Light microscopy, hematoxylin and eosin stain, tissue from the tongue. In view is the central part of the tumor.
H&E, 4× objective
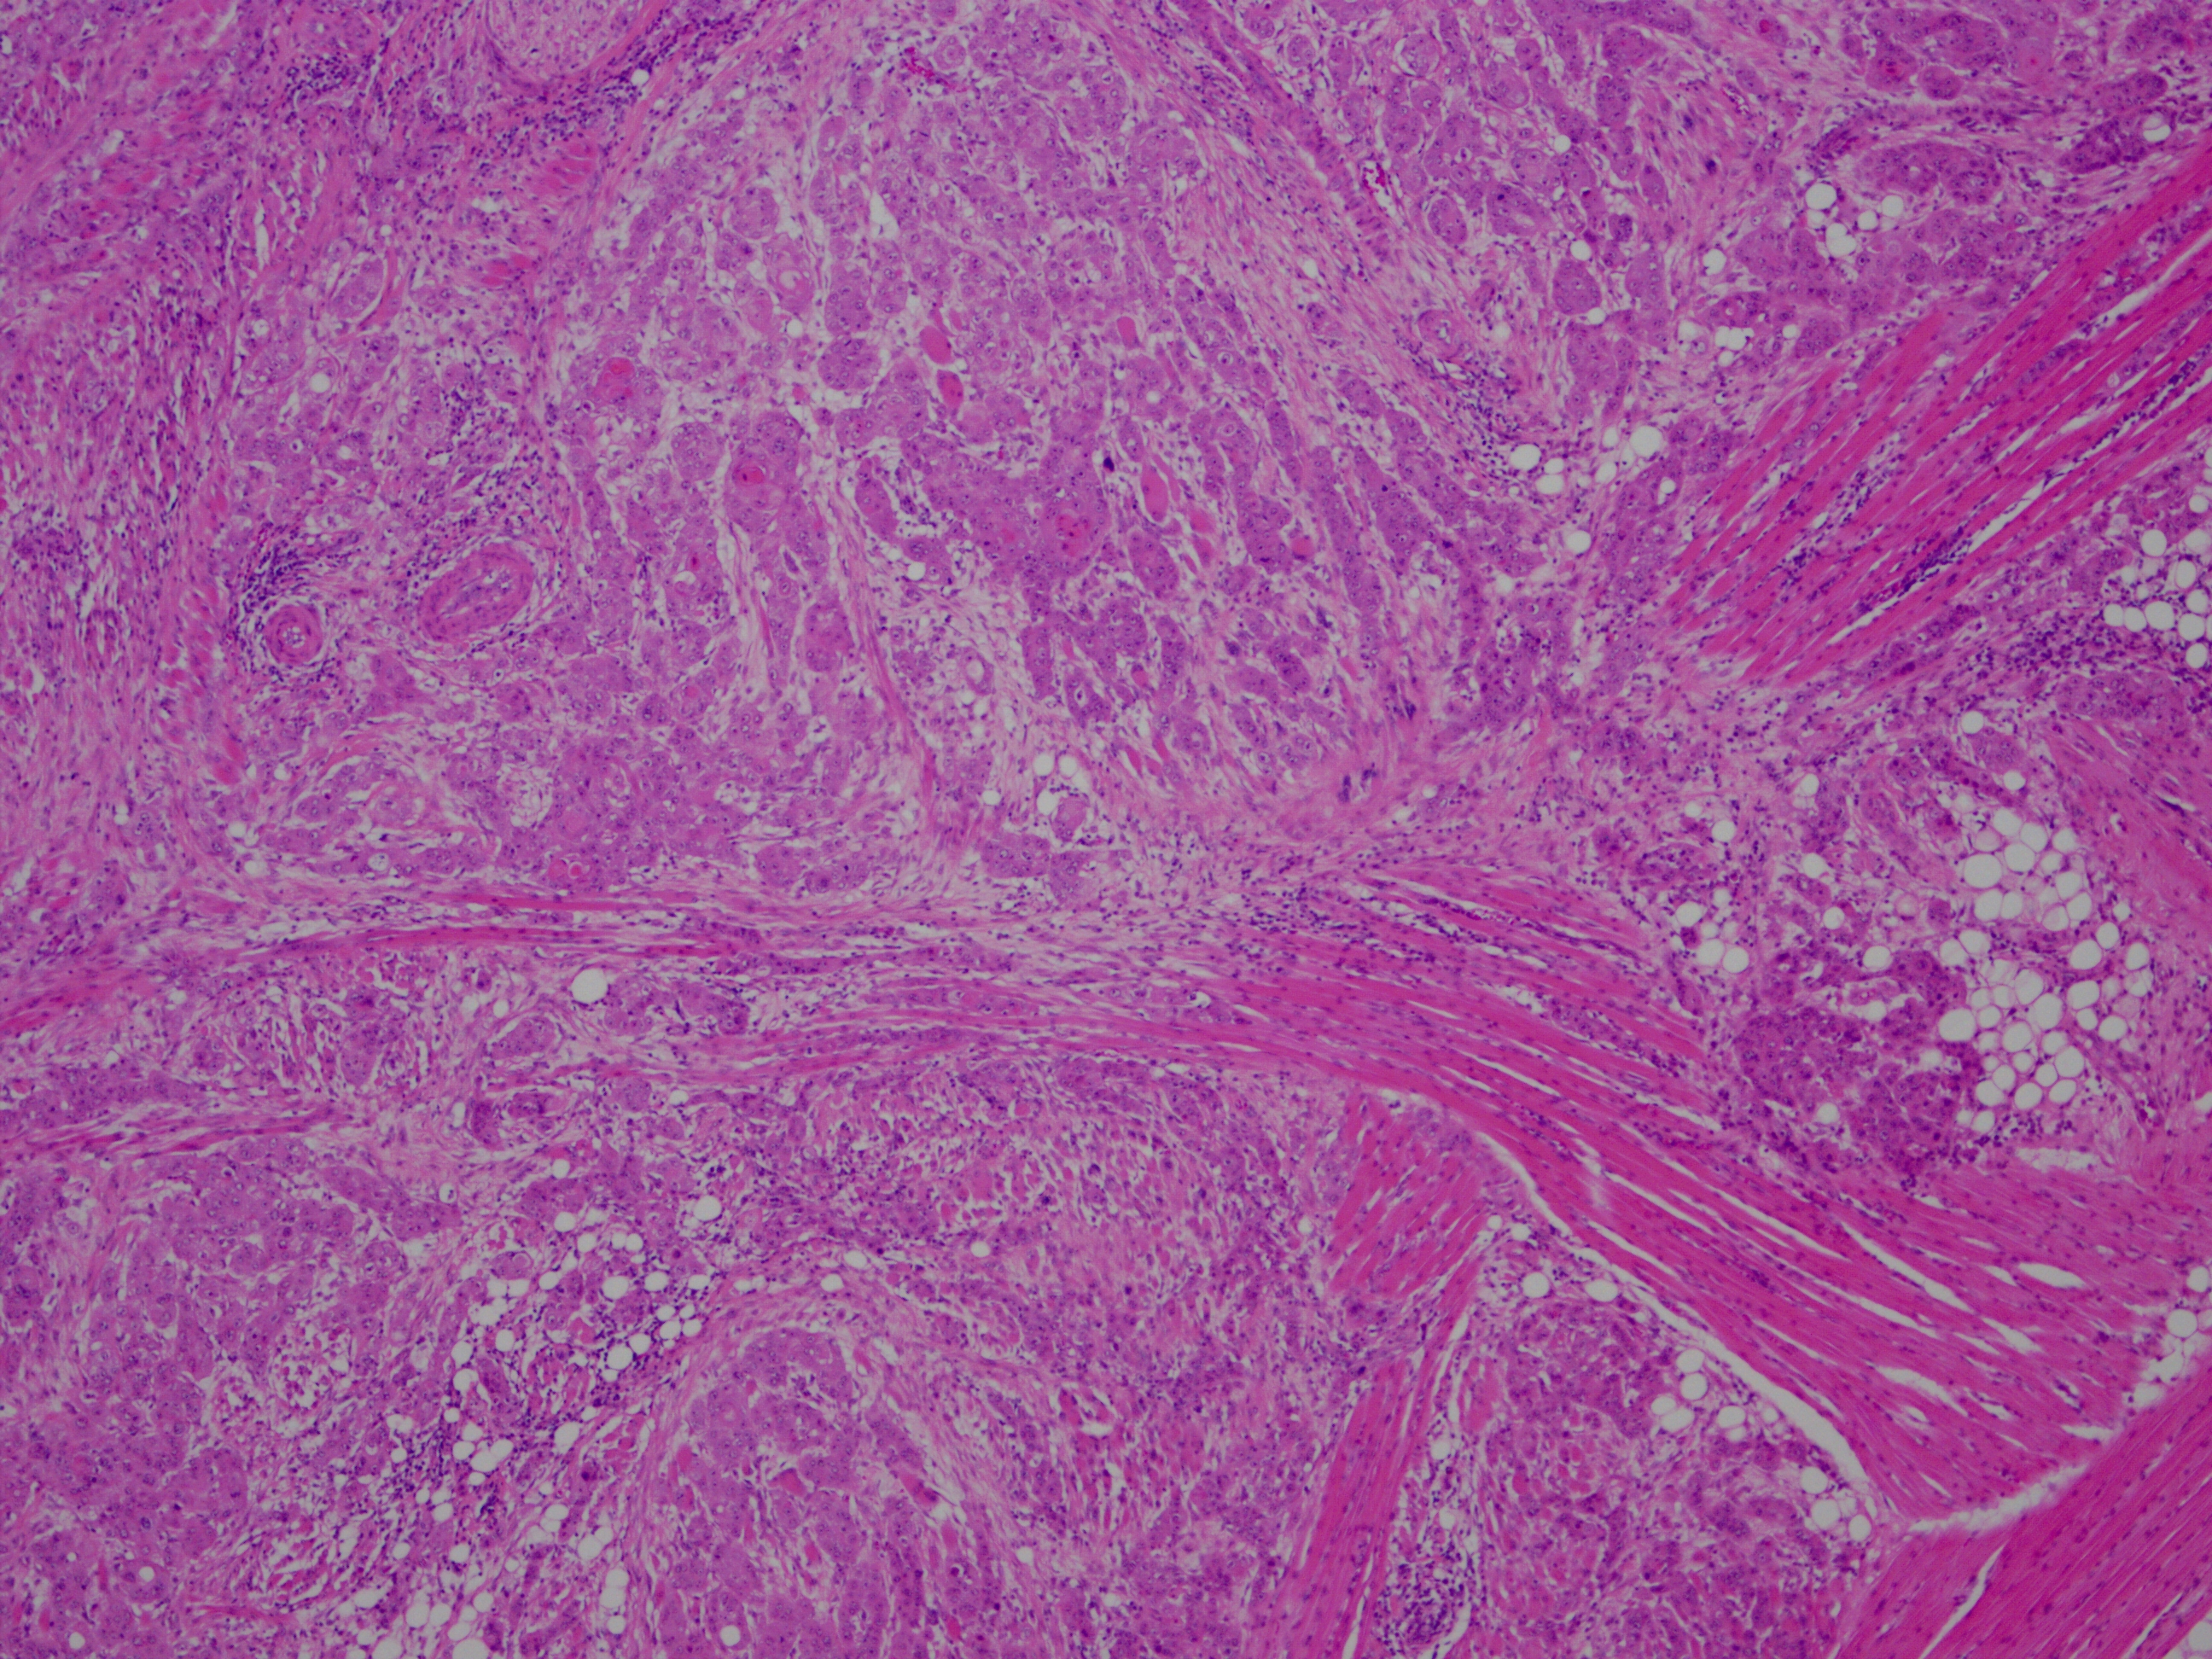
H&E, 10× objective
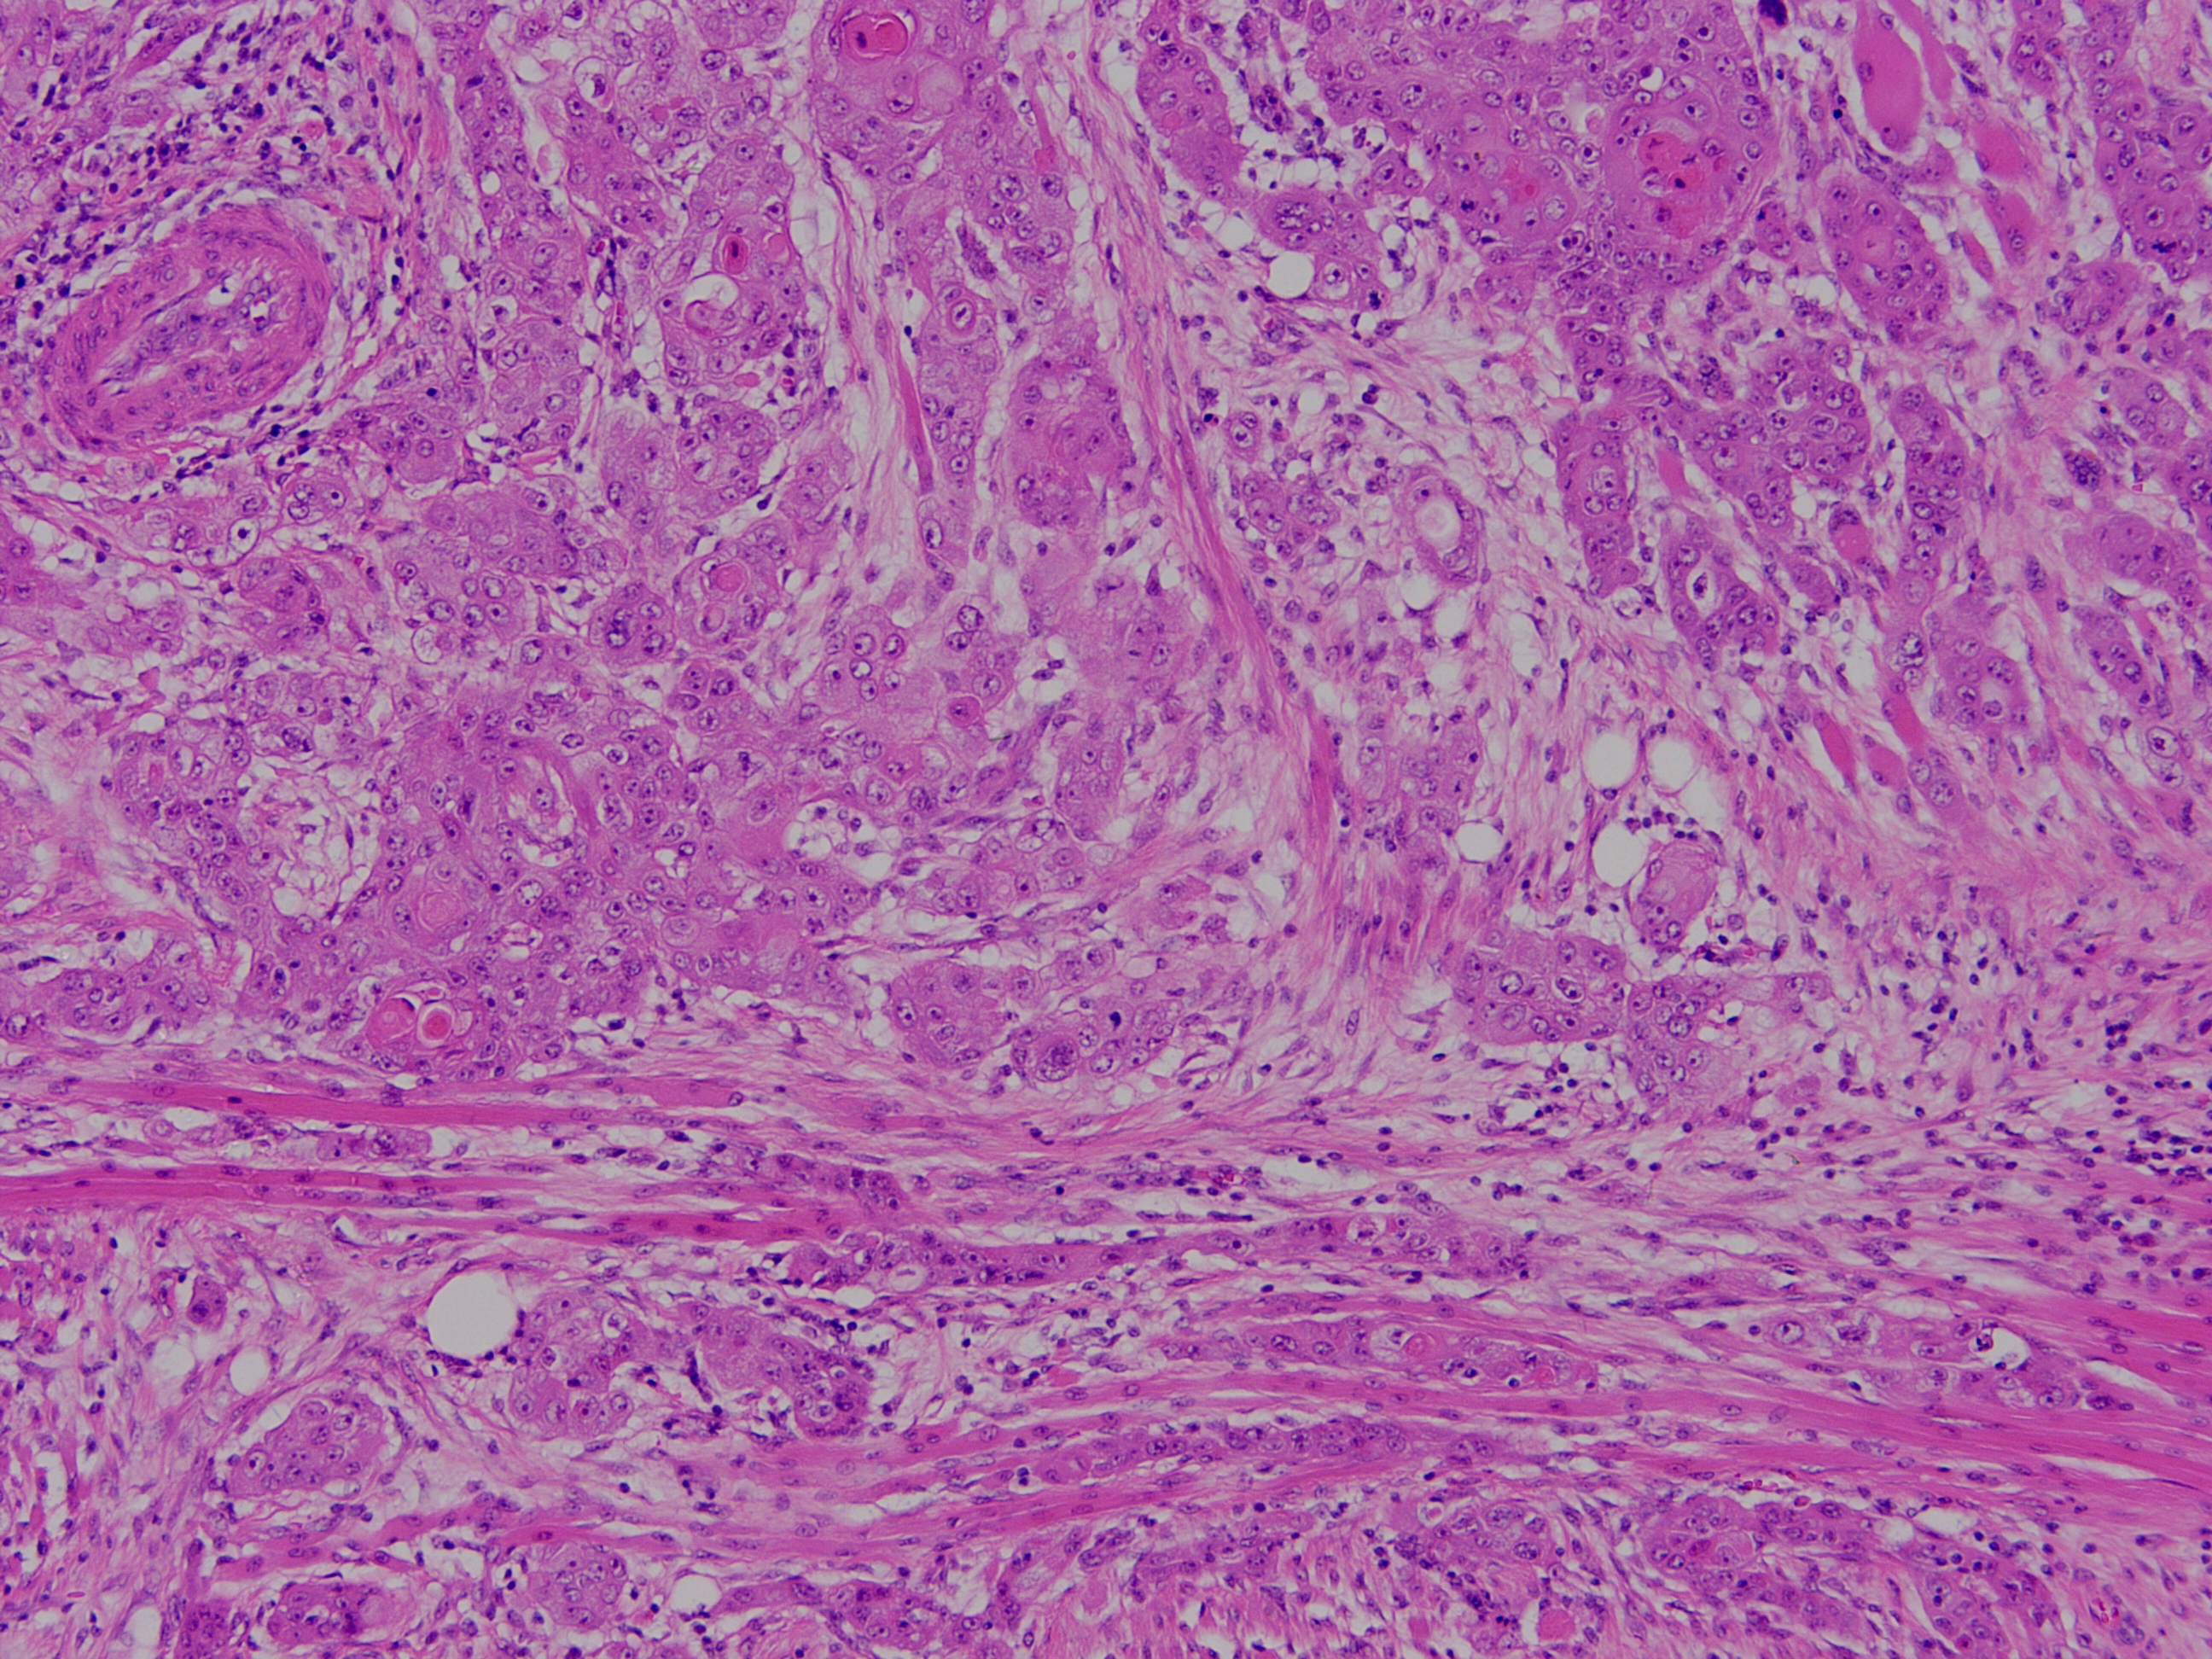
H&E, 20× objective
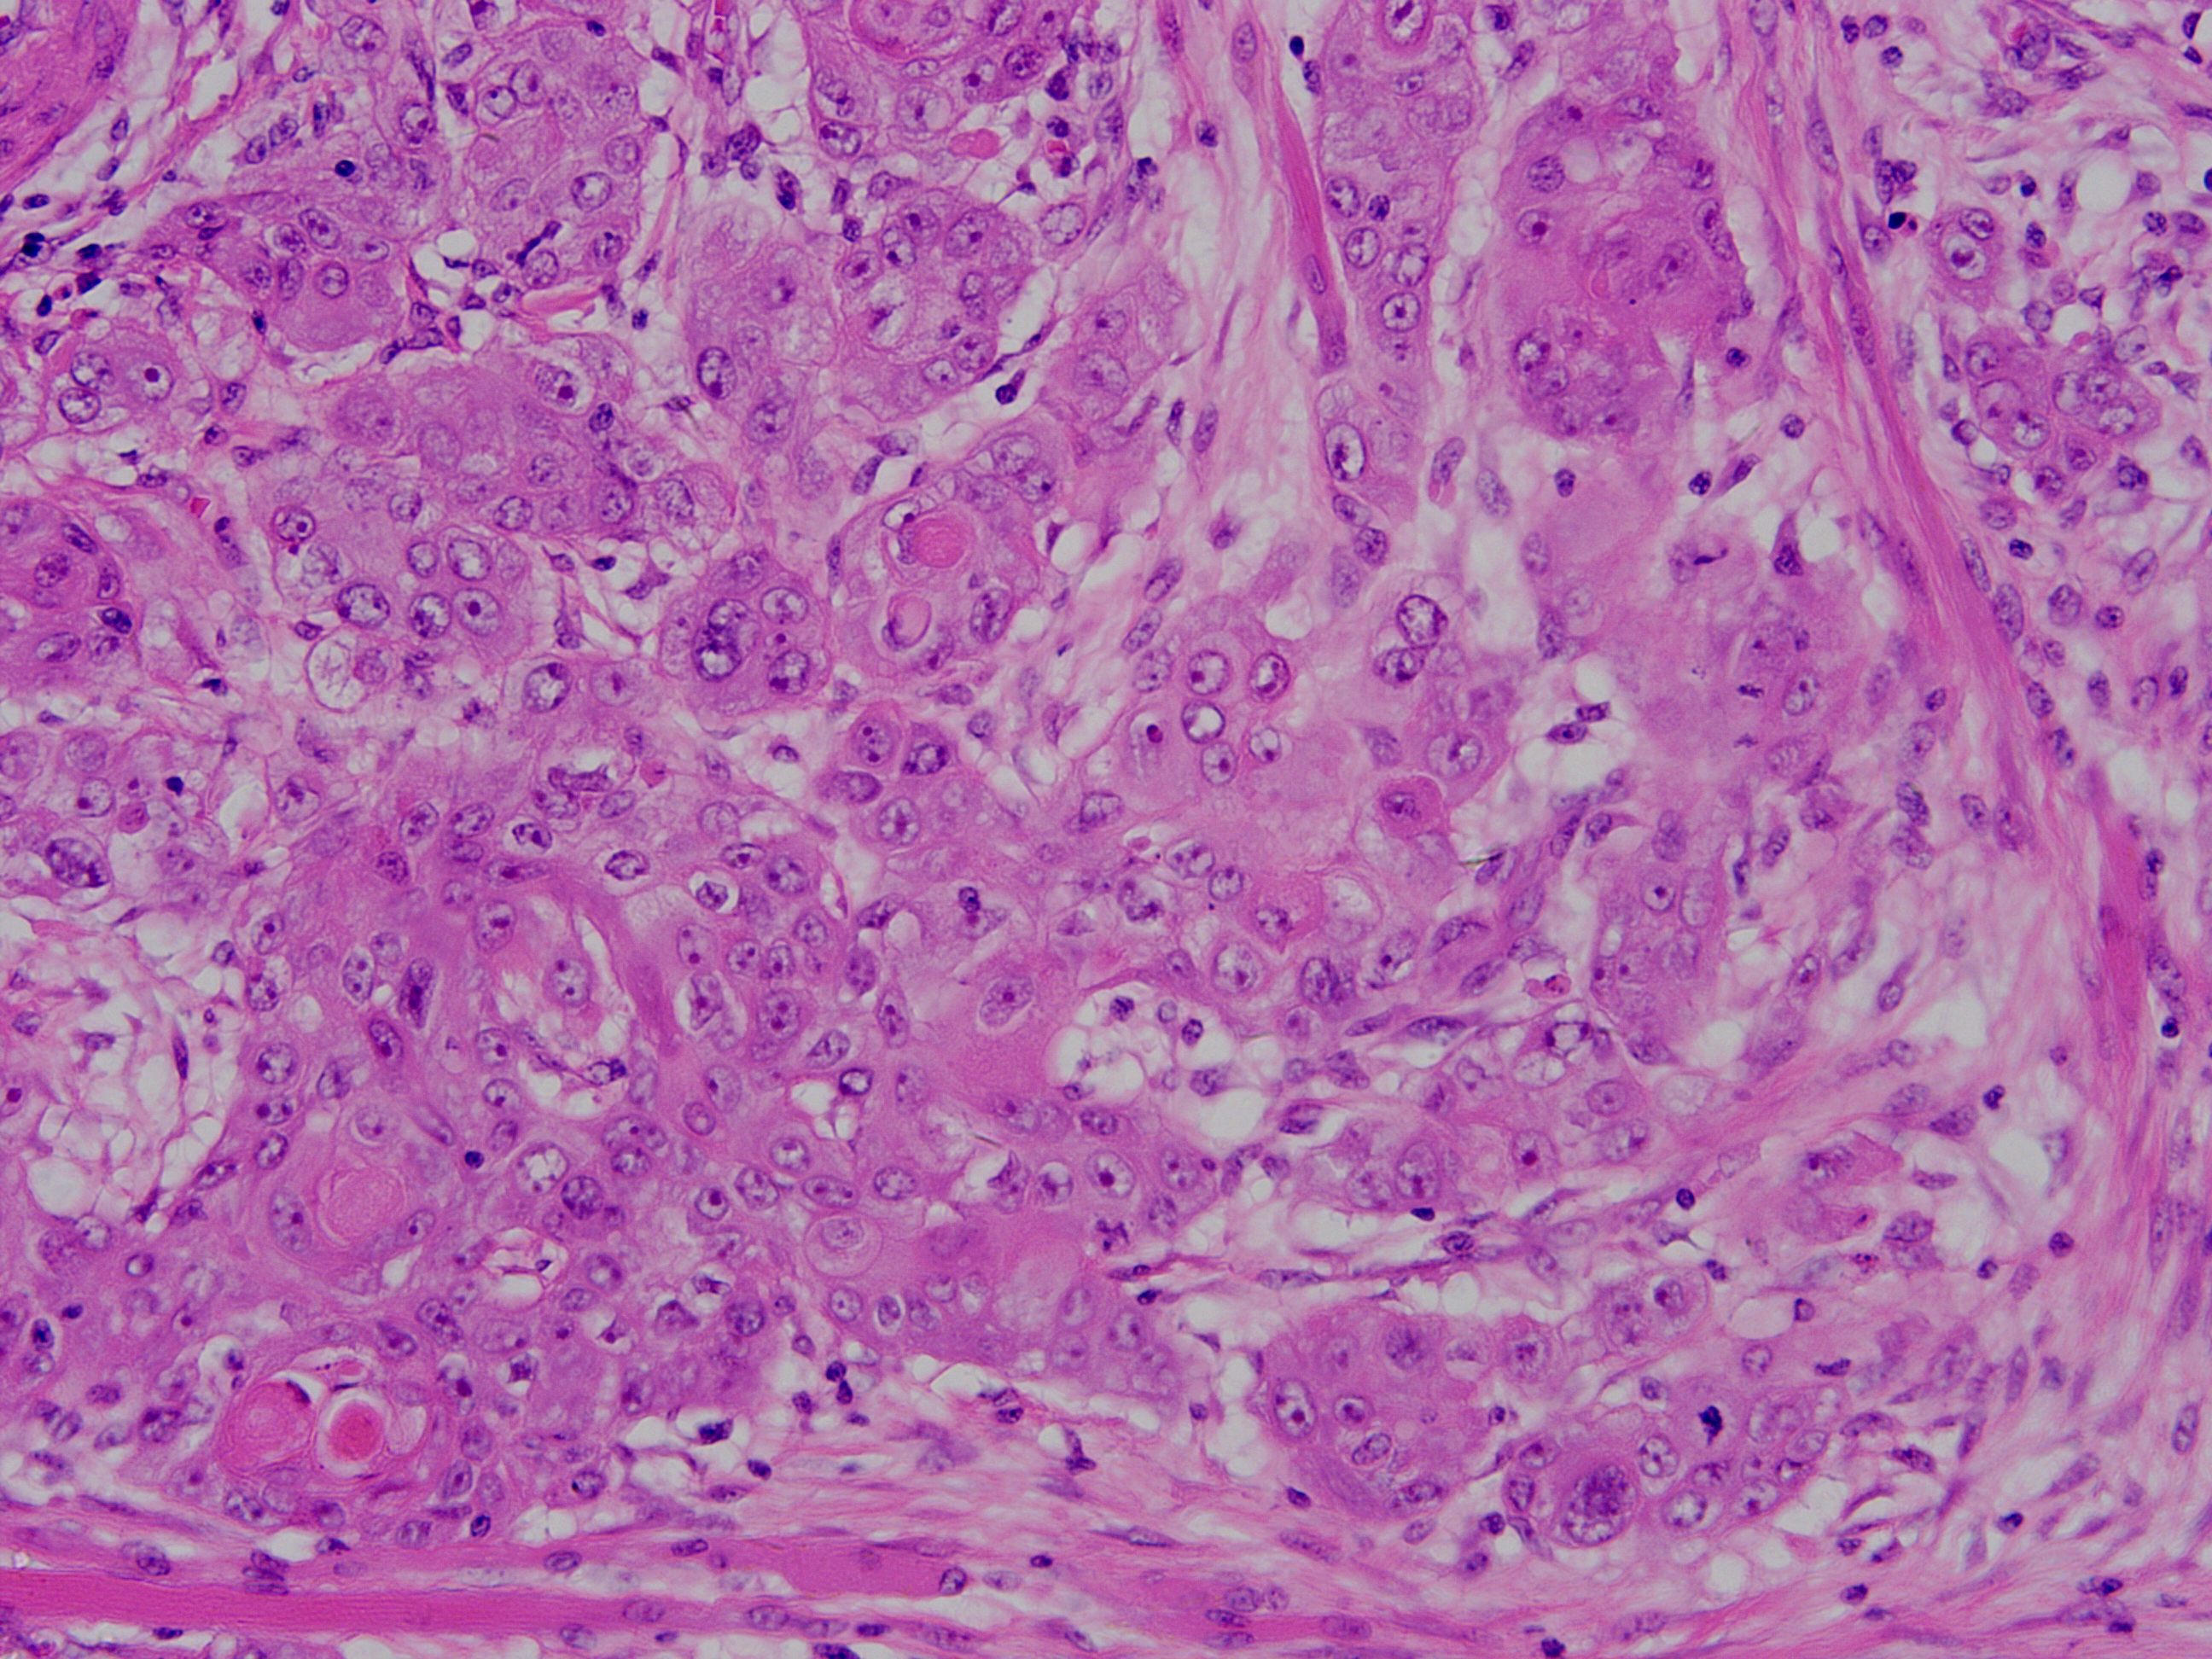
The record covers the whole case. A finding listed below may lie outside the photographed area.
Diagnosis: squamous cell carcinoma
Tumor differentiation: moderately differentiated
Vascular invasion: not recorded
Perineural invasion (PNI): not recorded
Lymph node metastasis: not recorded
Resection margin: negative